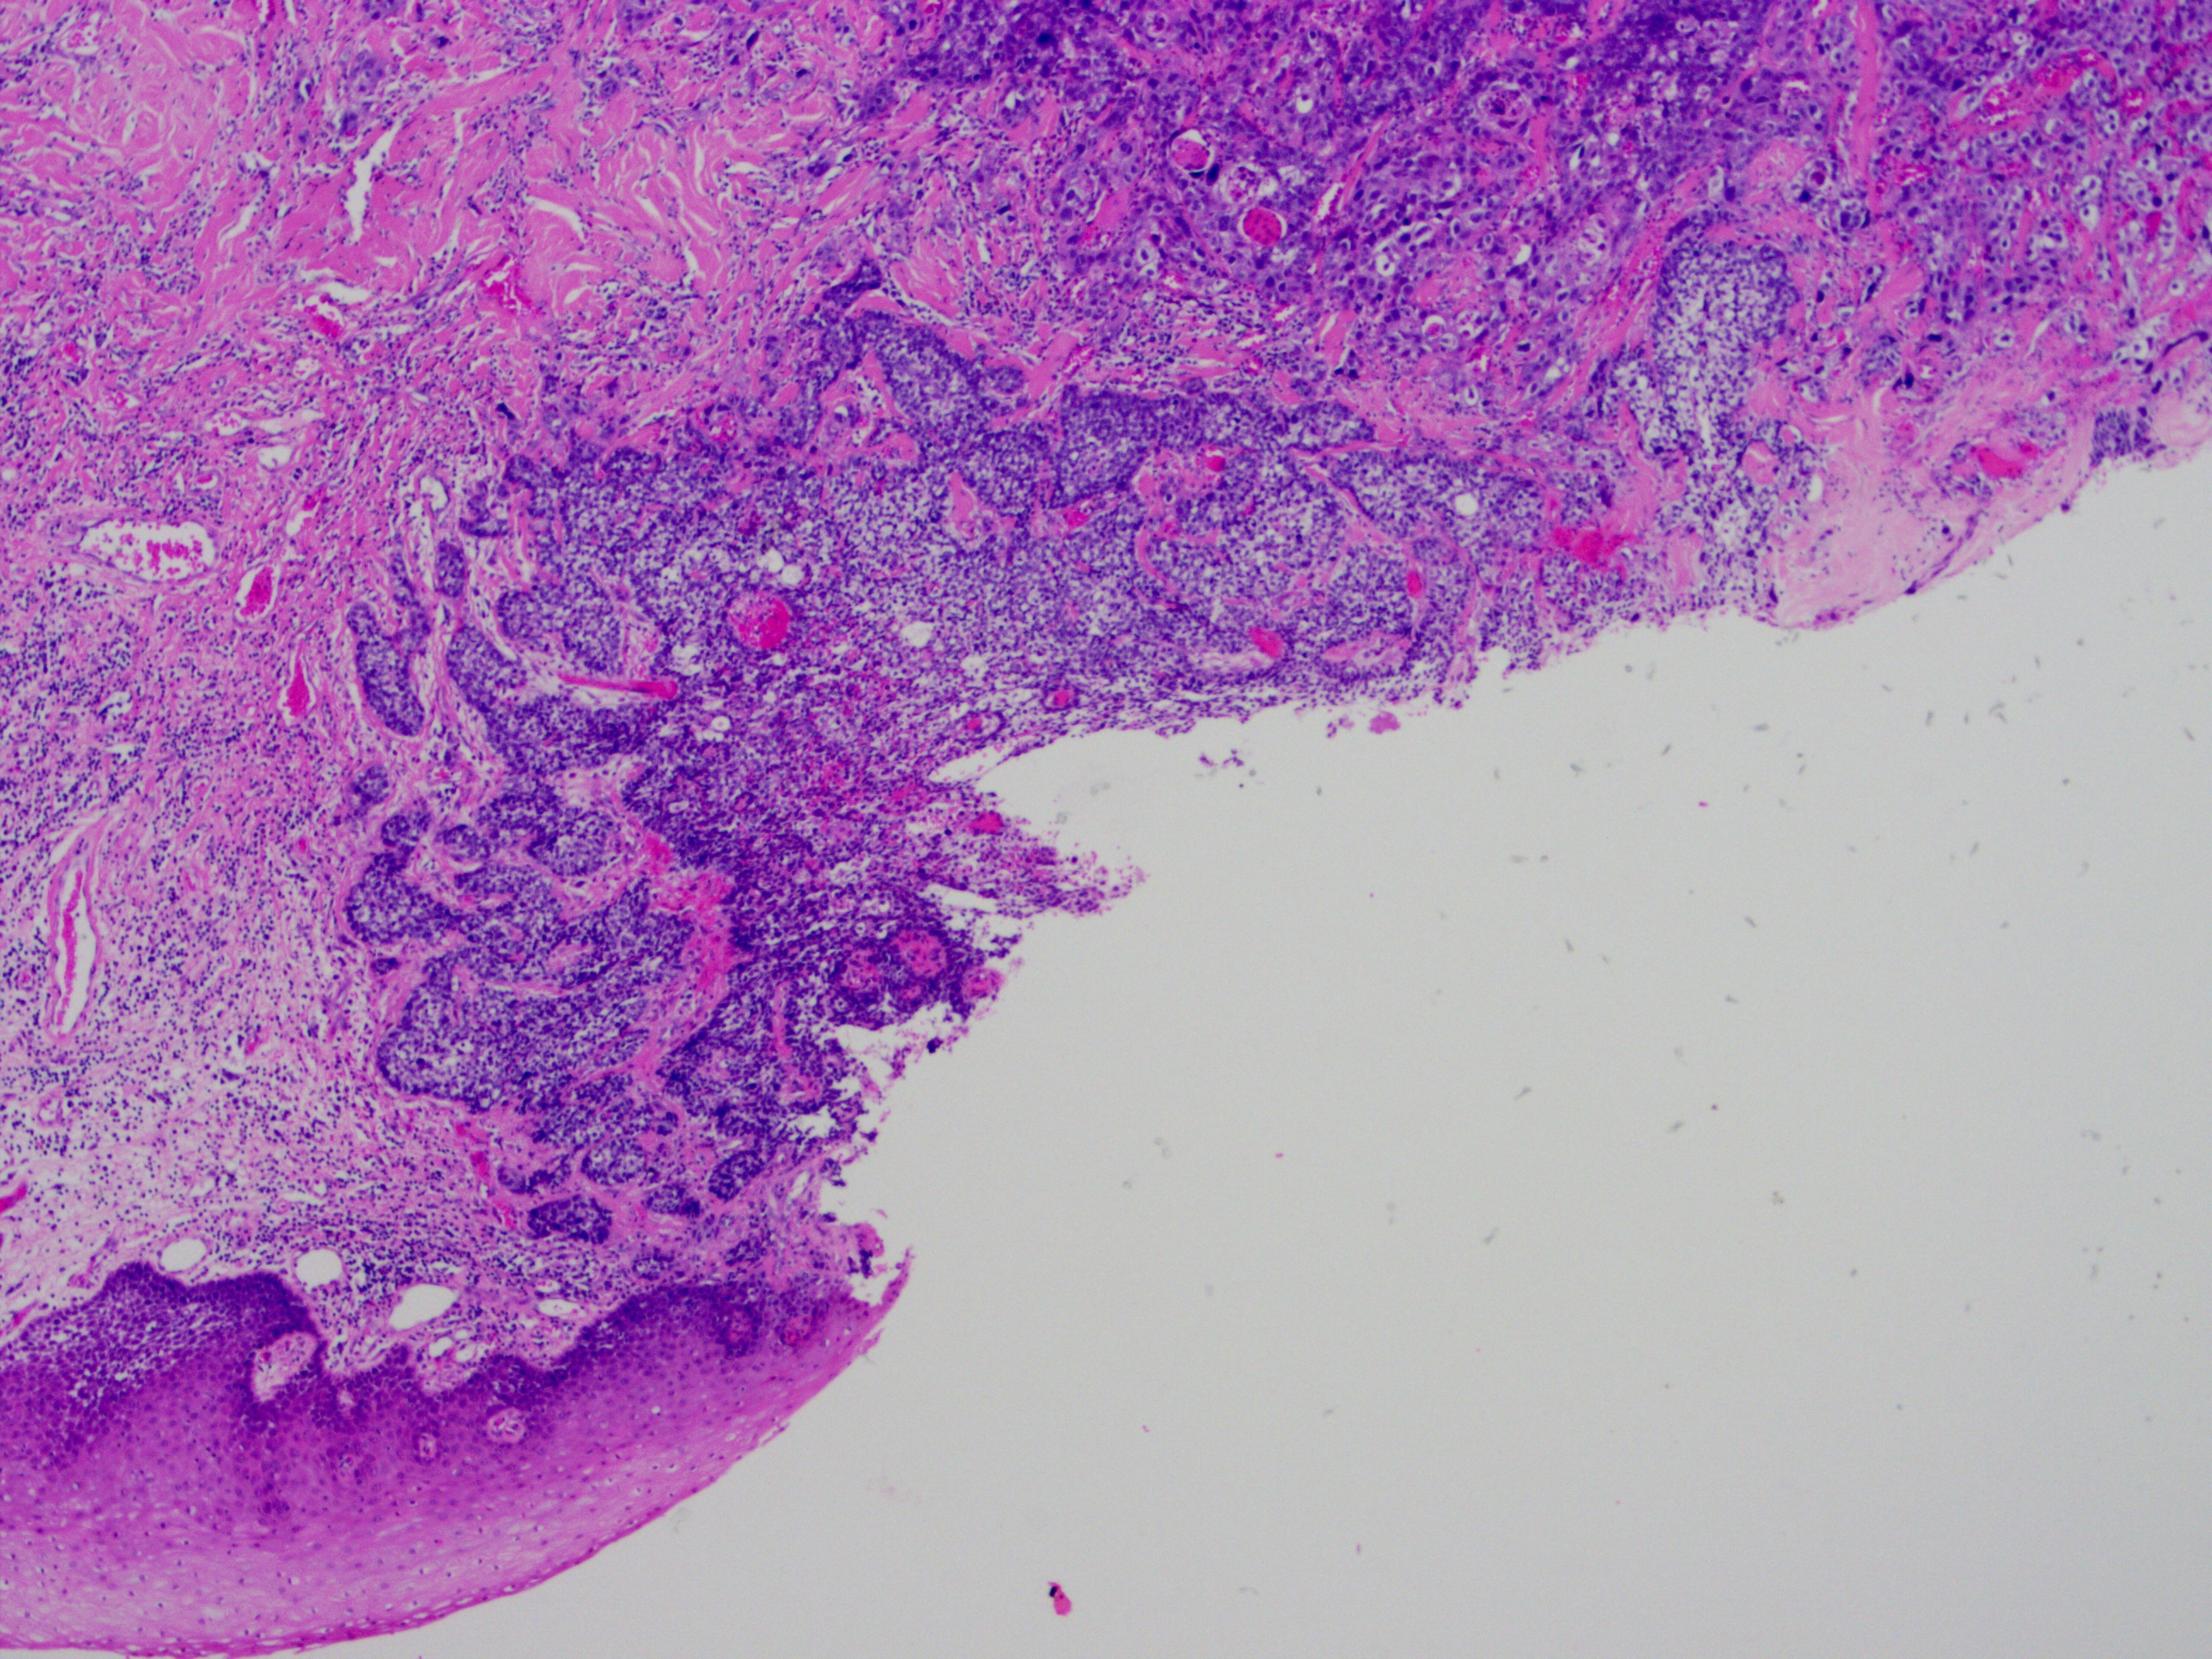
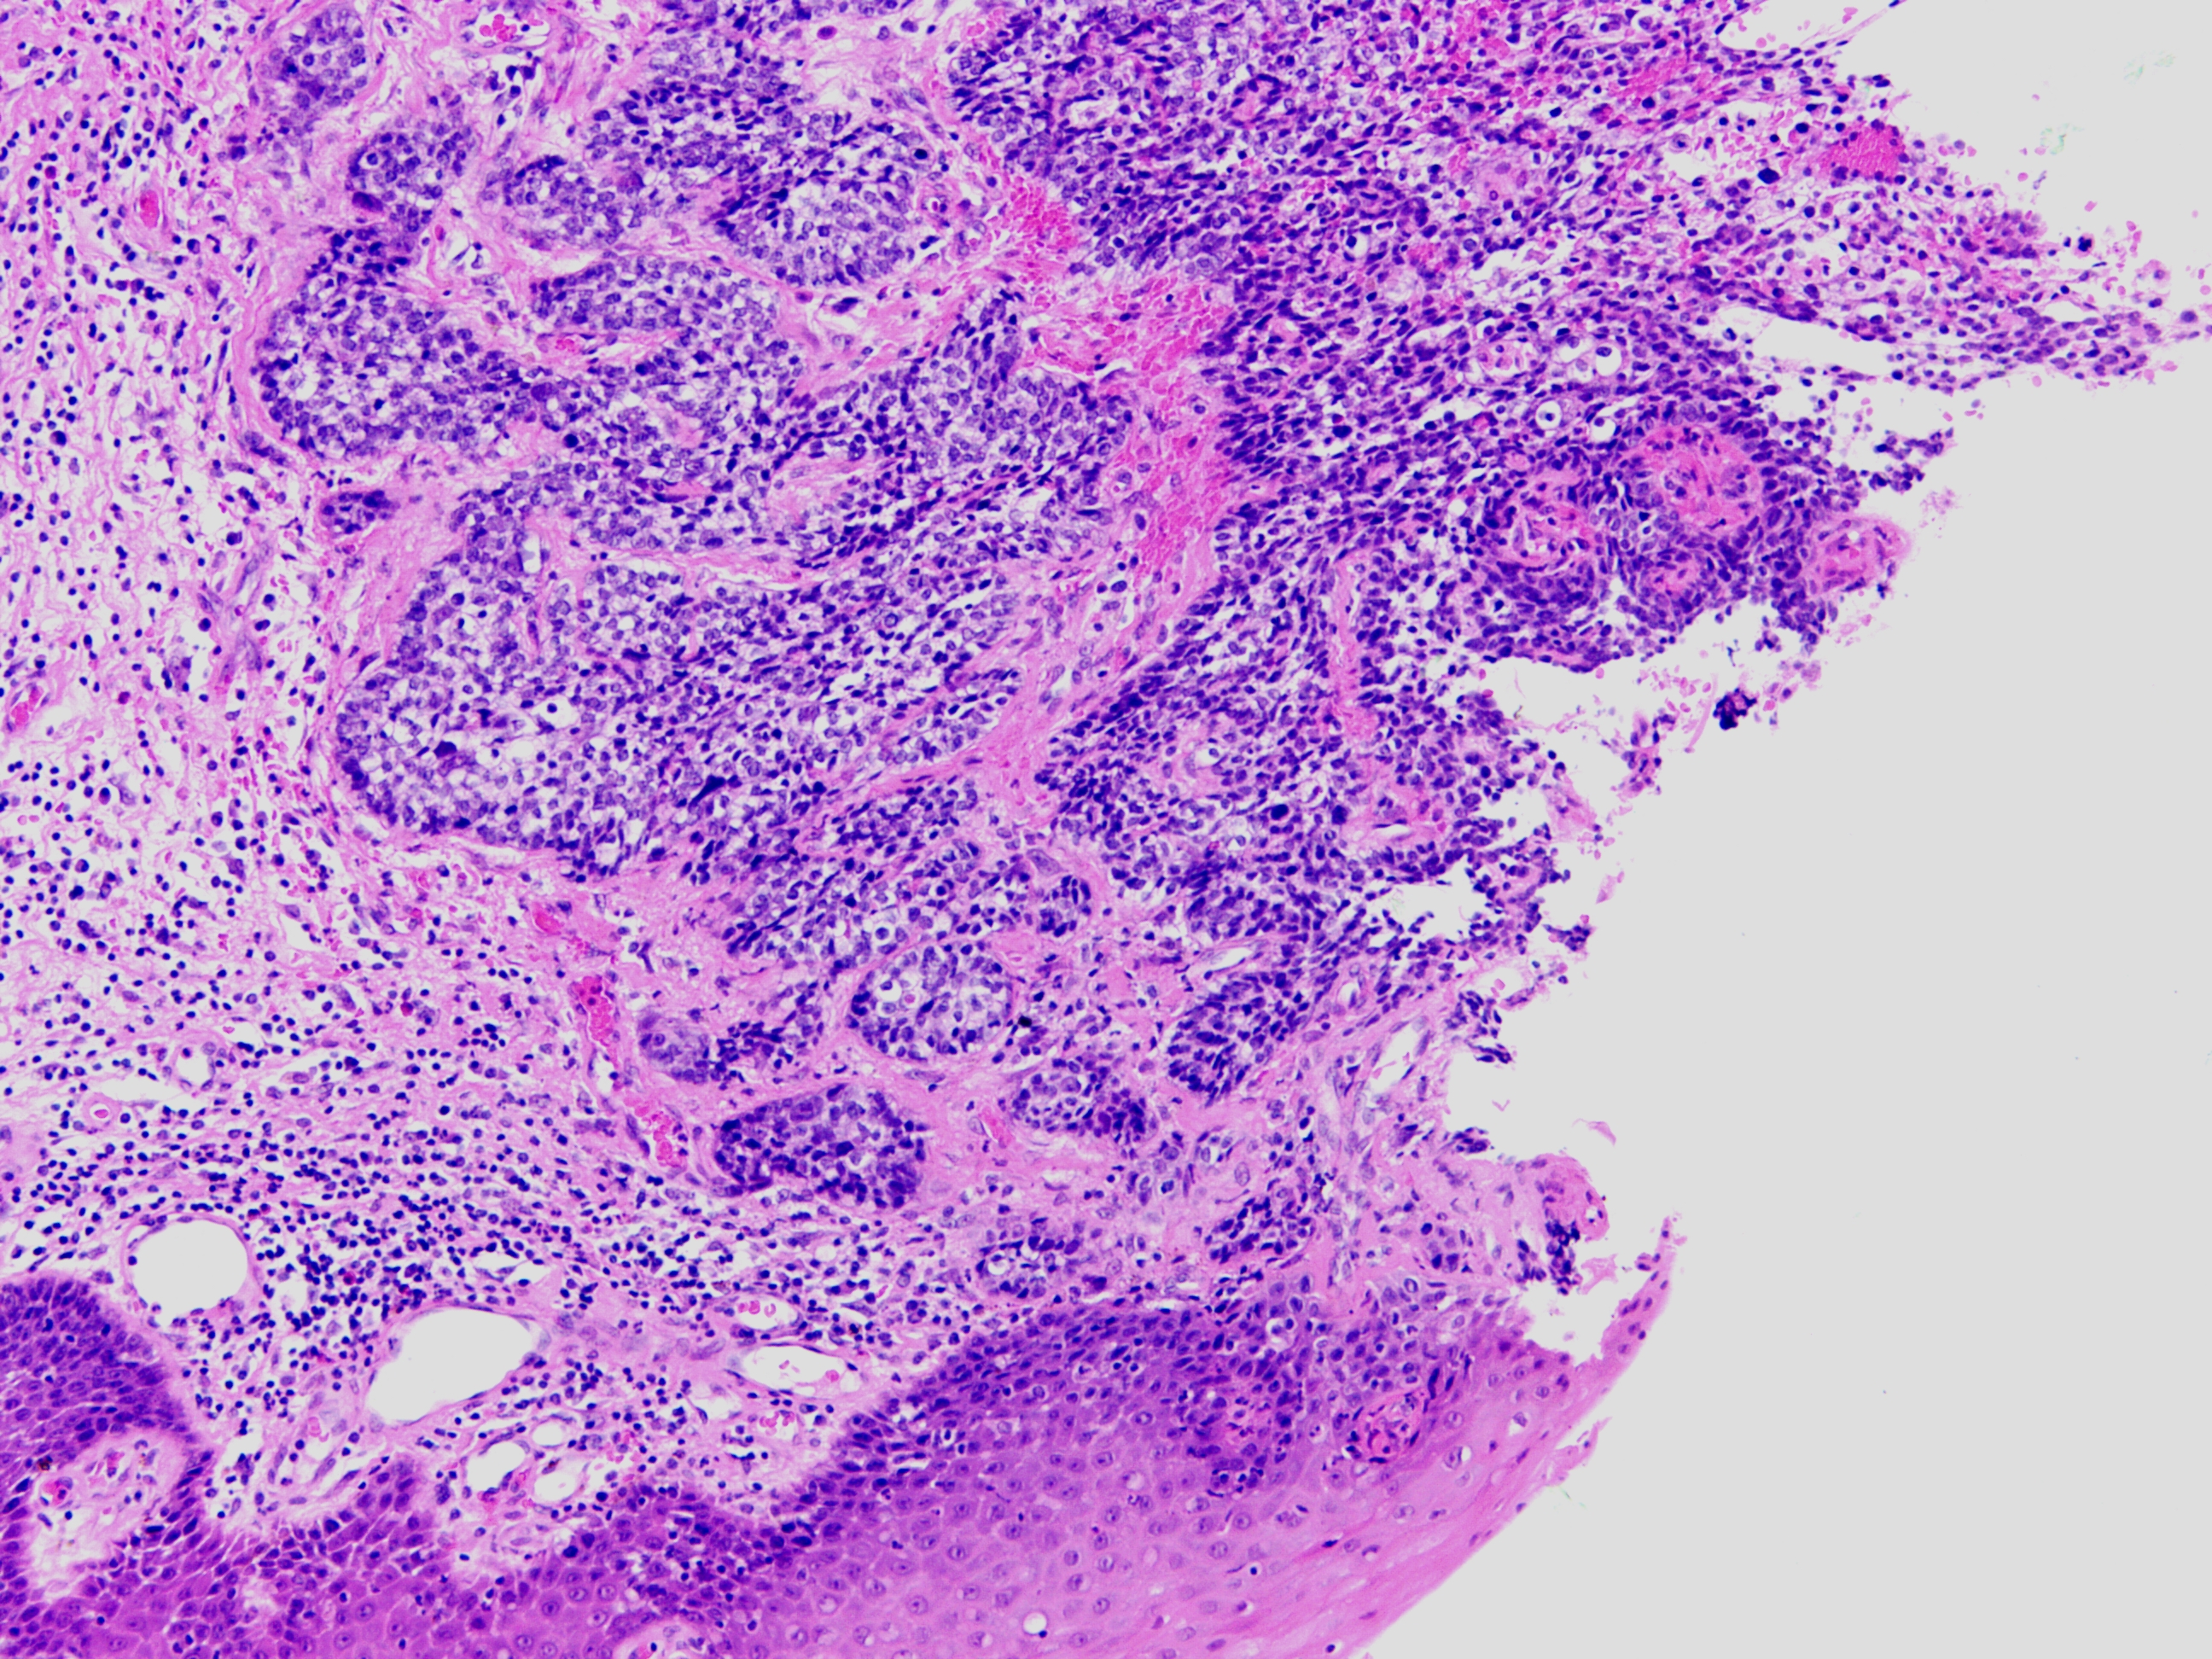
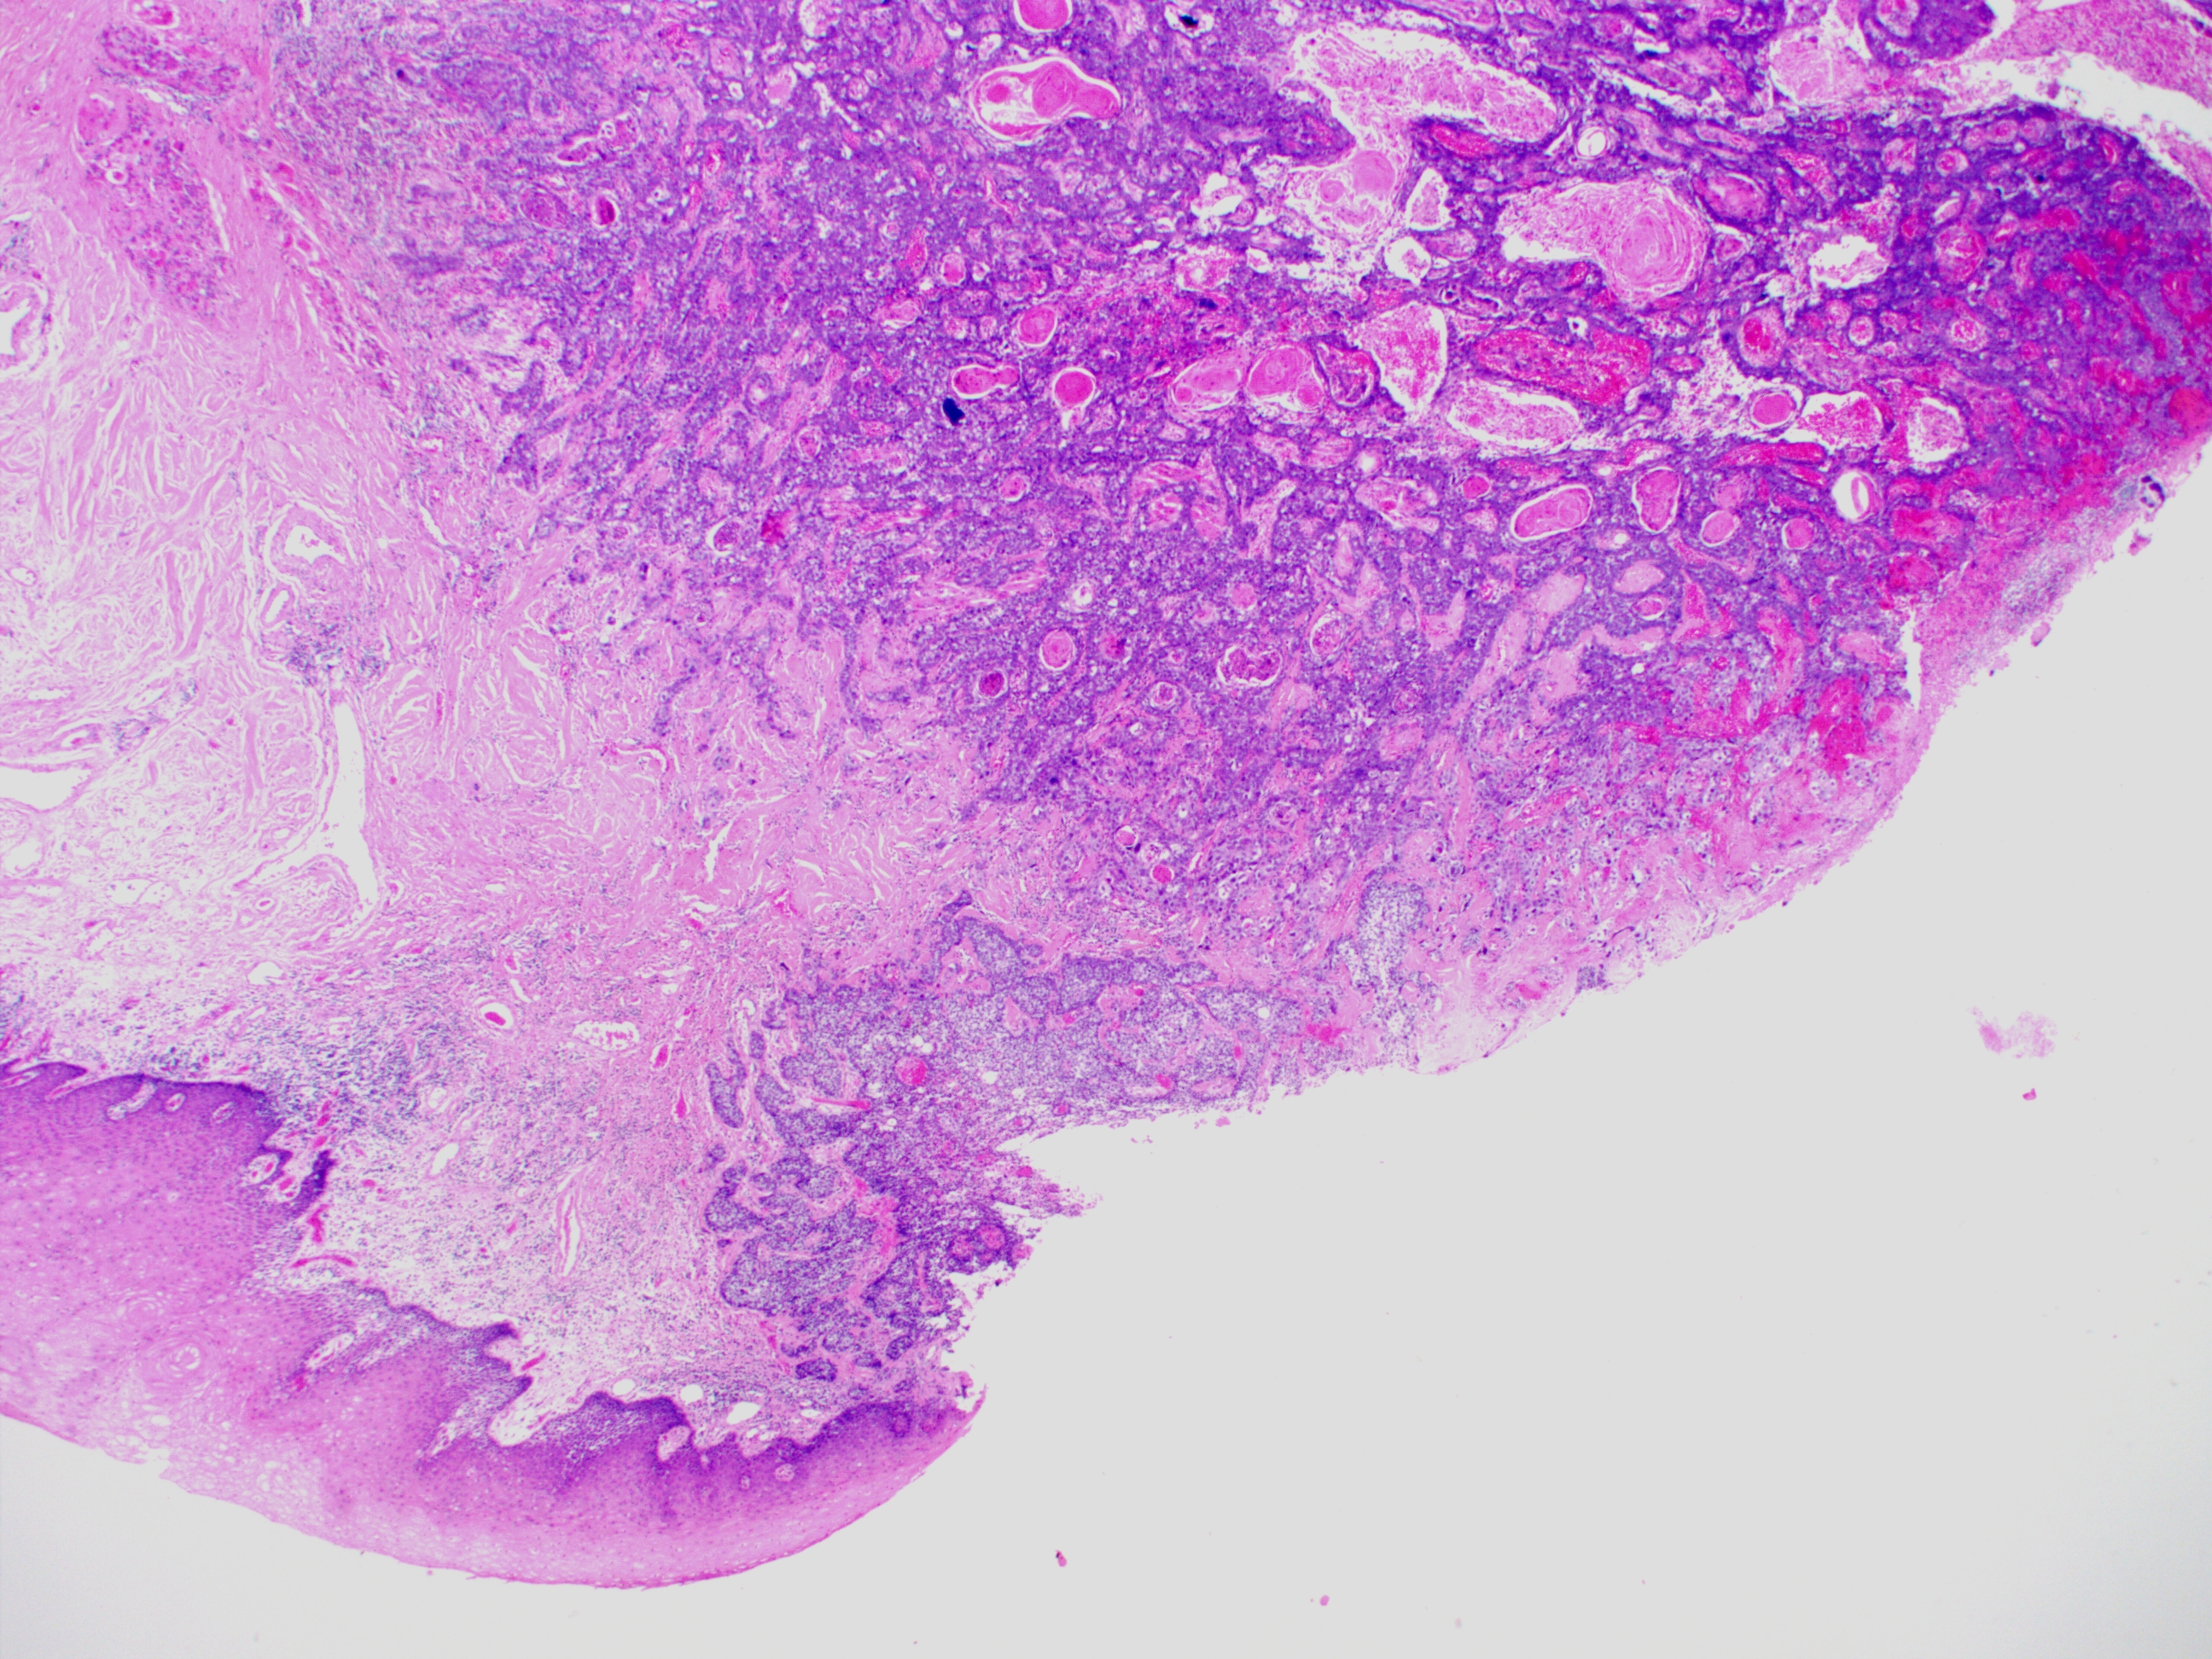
Histology of a lesion of the oropharynx or palate (H&E). The pathologist photographed the lesion at original magnifications of x40, x100 and x20, in that order.
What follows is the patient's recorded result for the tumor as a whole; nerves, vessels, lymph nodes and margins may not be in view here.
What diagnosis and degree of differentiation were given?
Squamous cell carcinoma, poorly differentiated.
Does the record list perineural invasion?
No.
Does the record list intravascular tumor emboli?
No.
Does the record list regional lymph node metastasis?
No.
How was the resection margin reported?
Clear of tumor.